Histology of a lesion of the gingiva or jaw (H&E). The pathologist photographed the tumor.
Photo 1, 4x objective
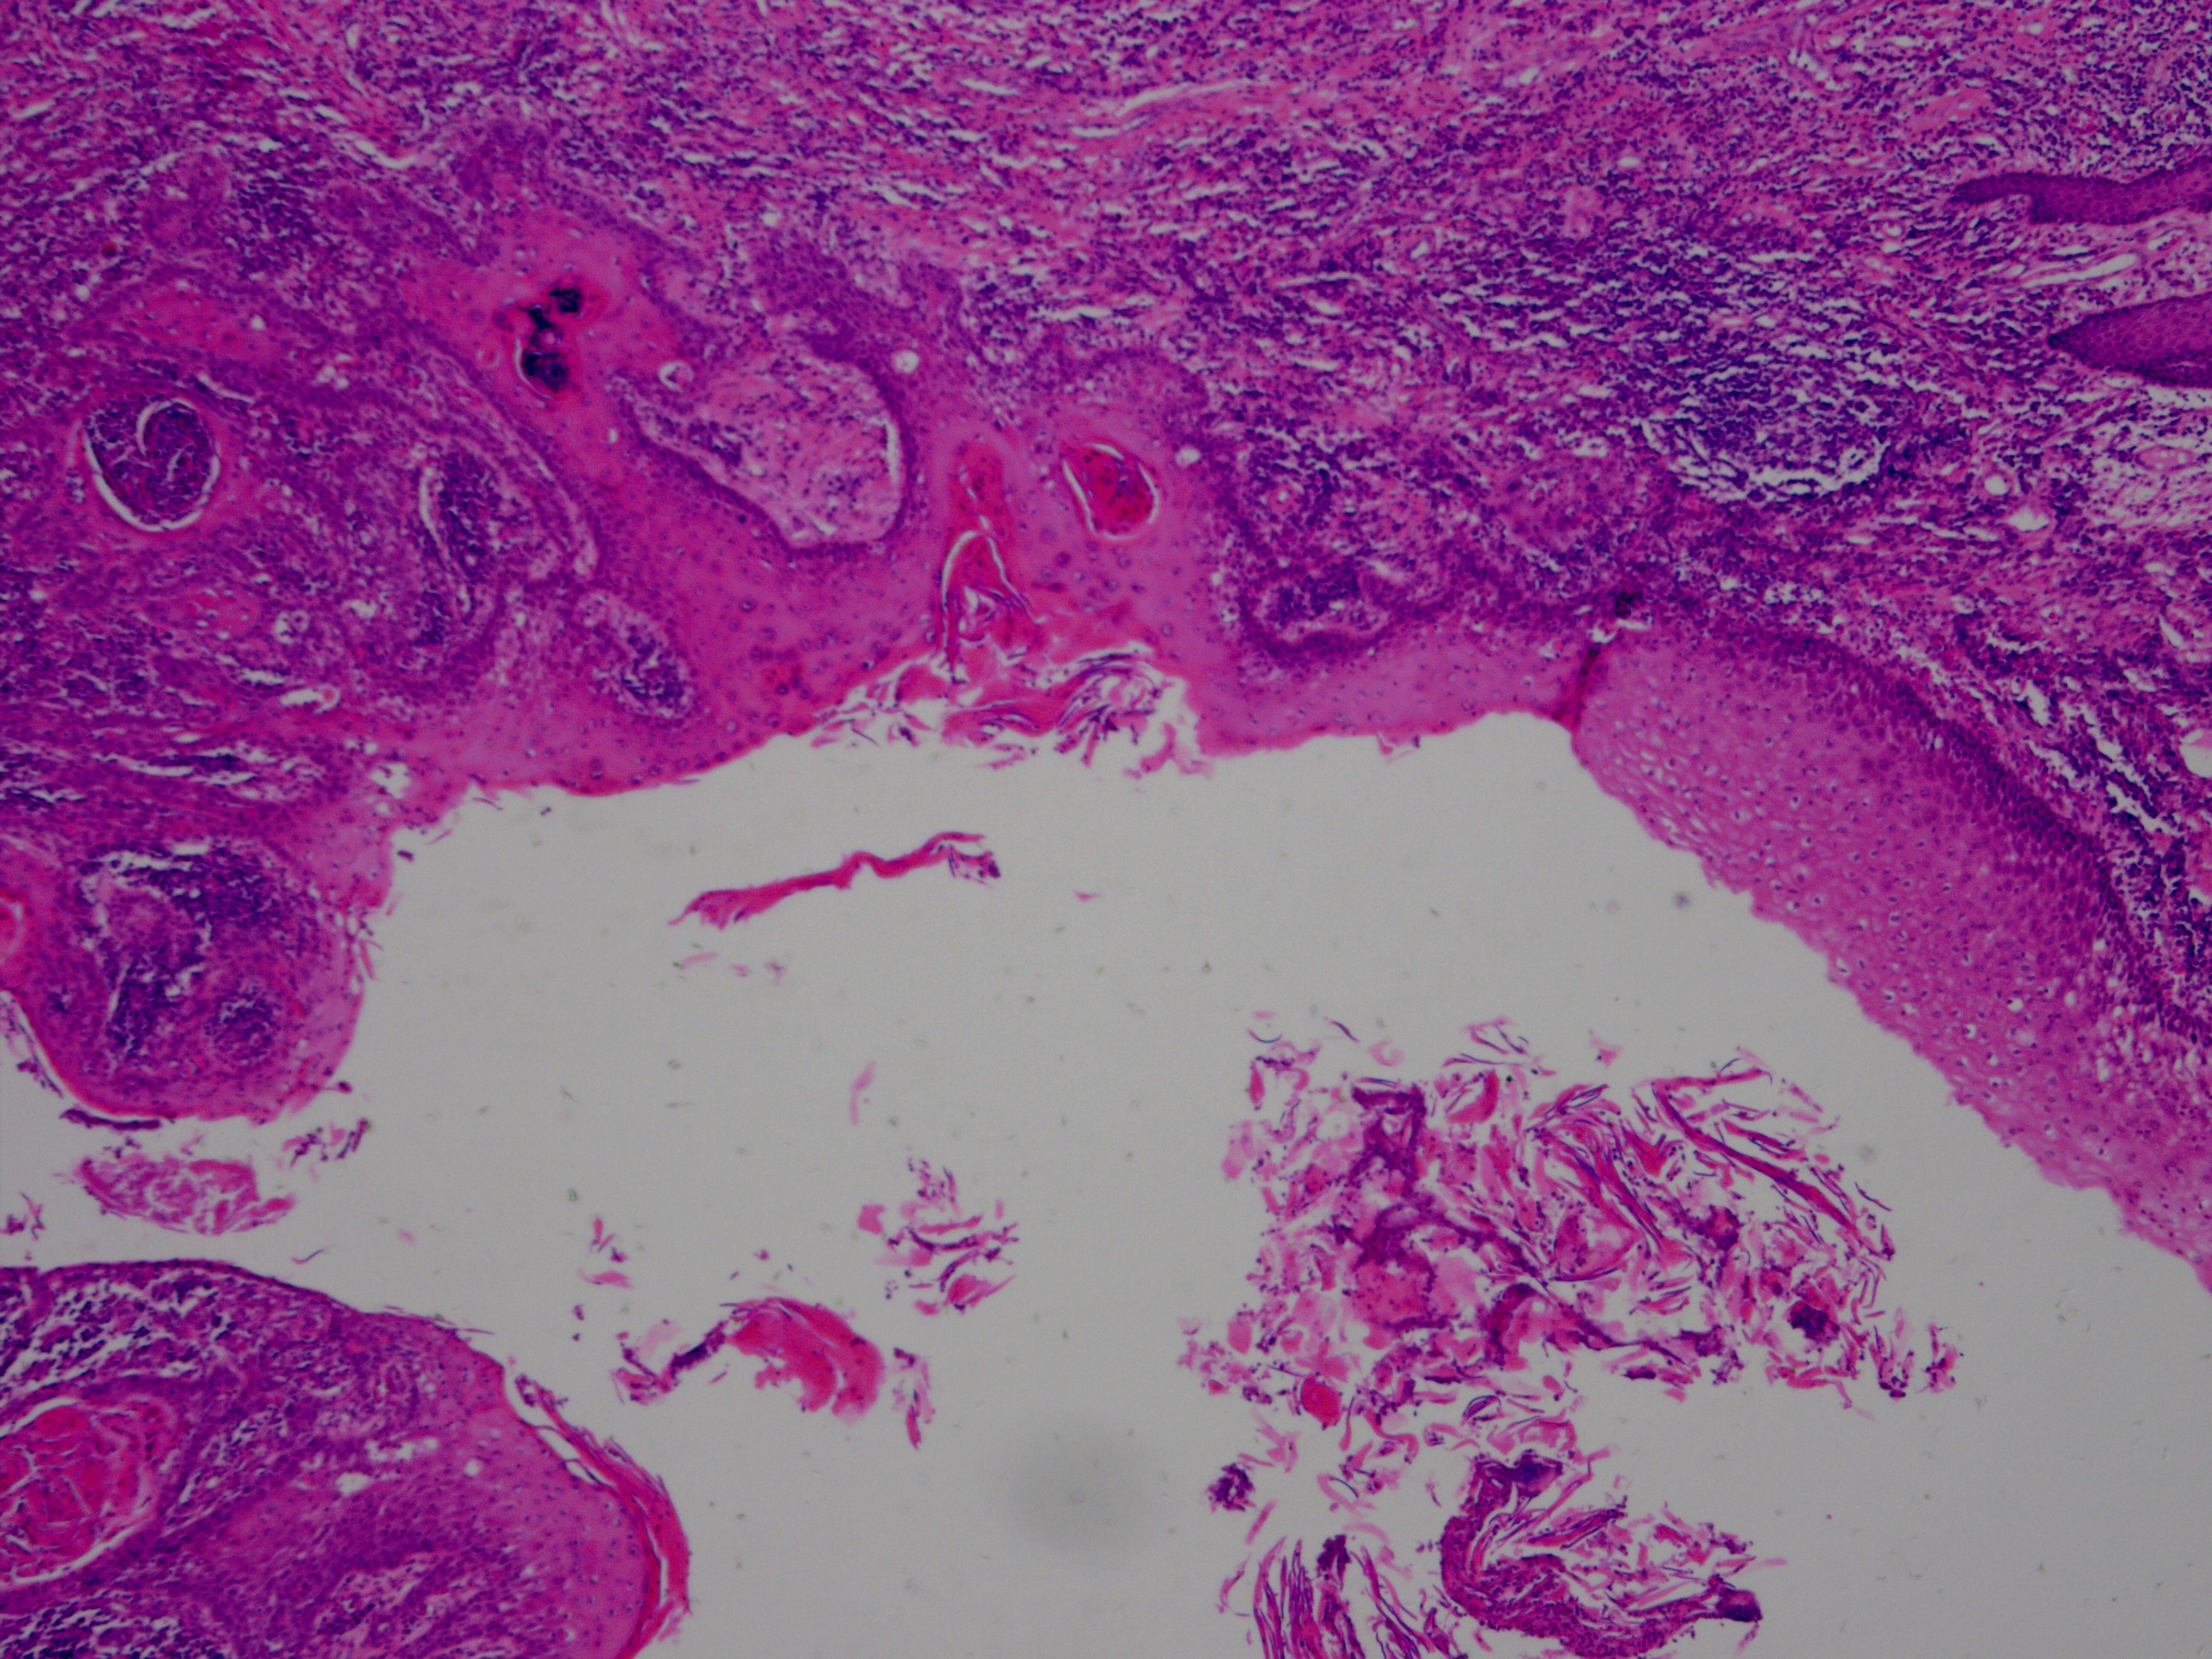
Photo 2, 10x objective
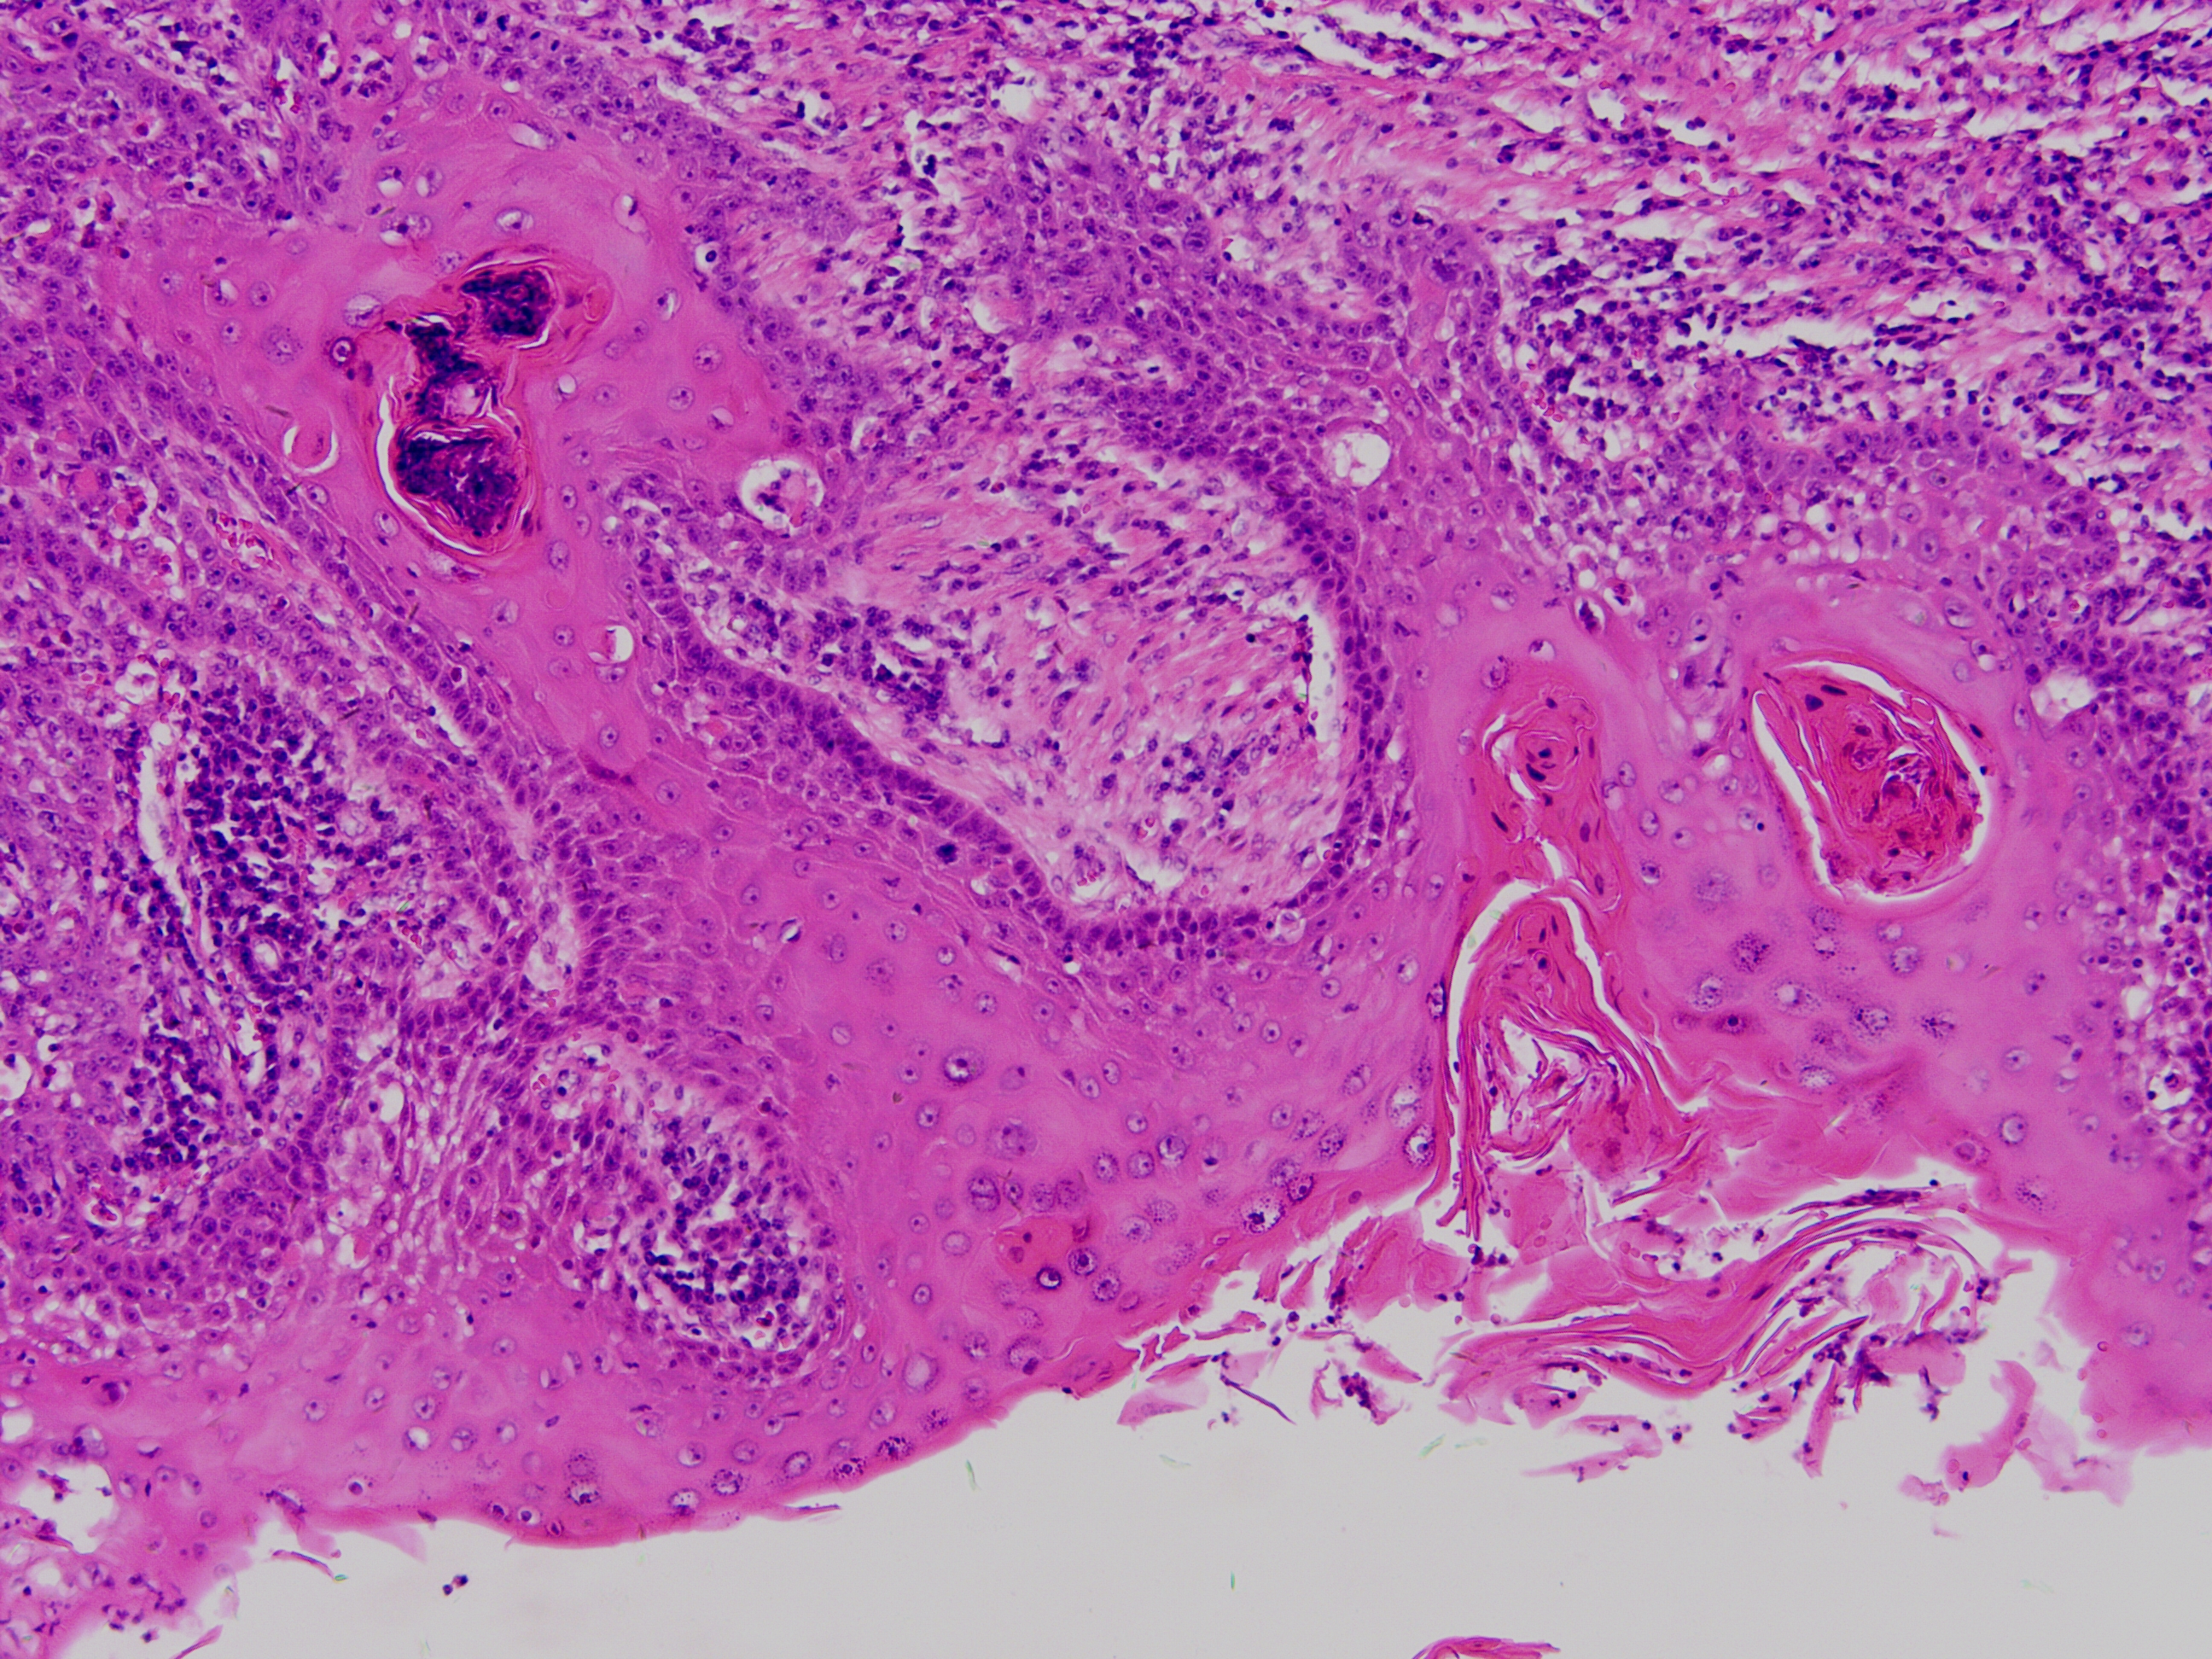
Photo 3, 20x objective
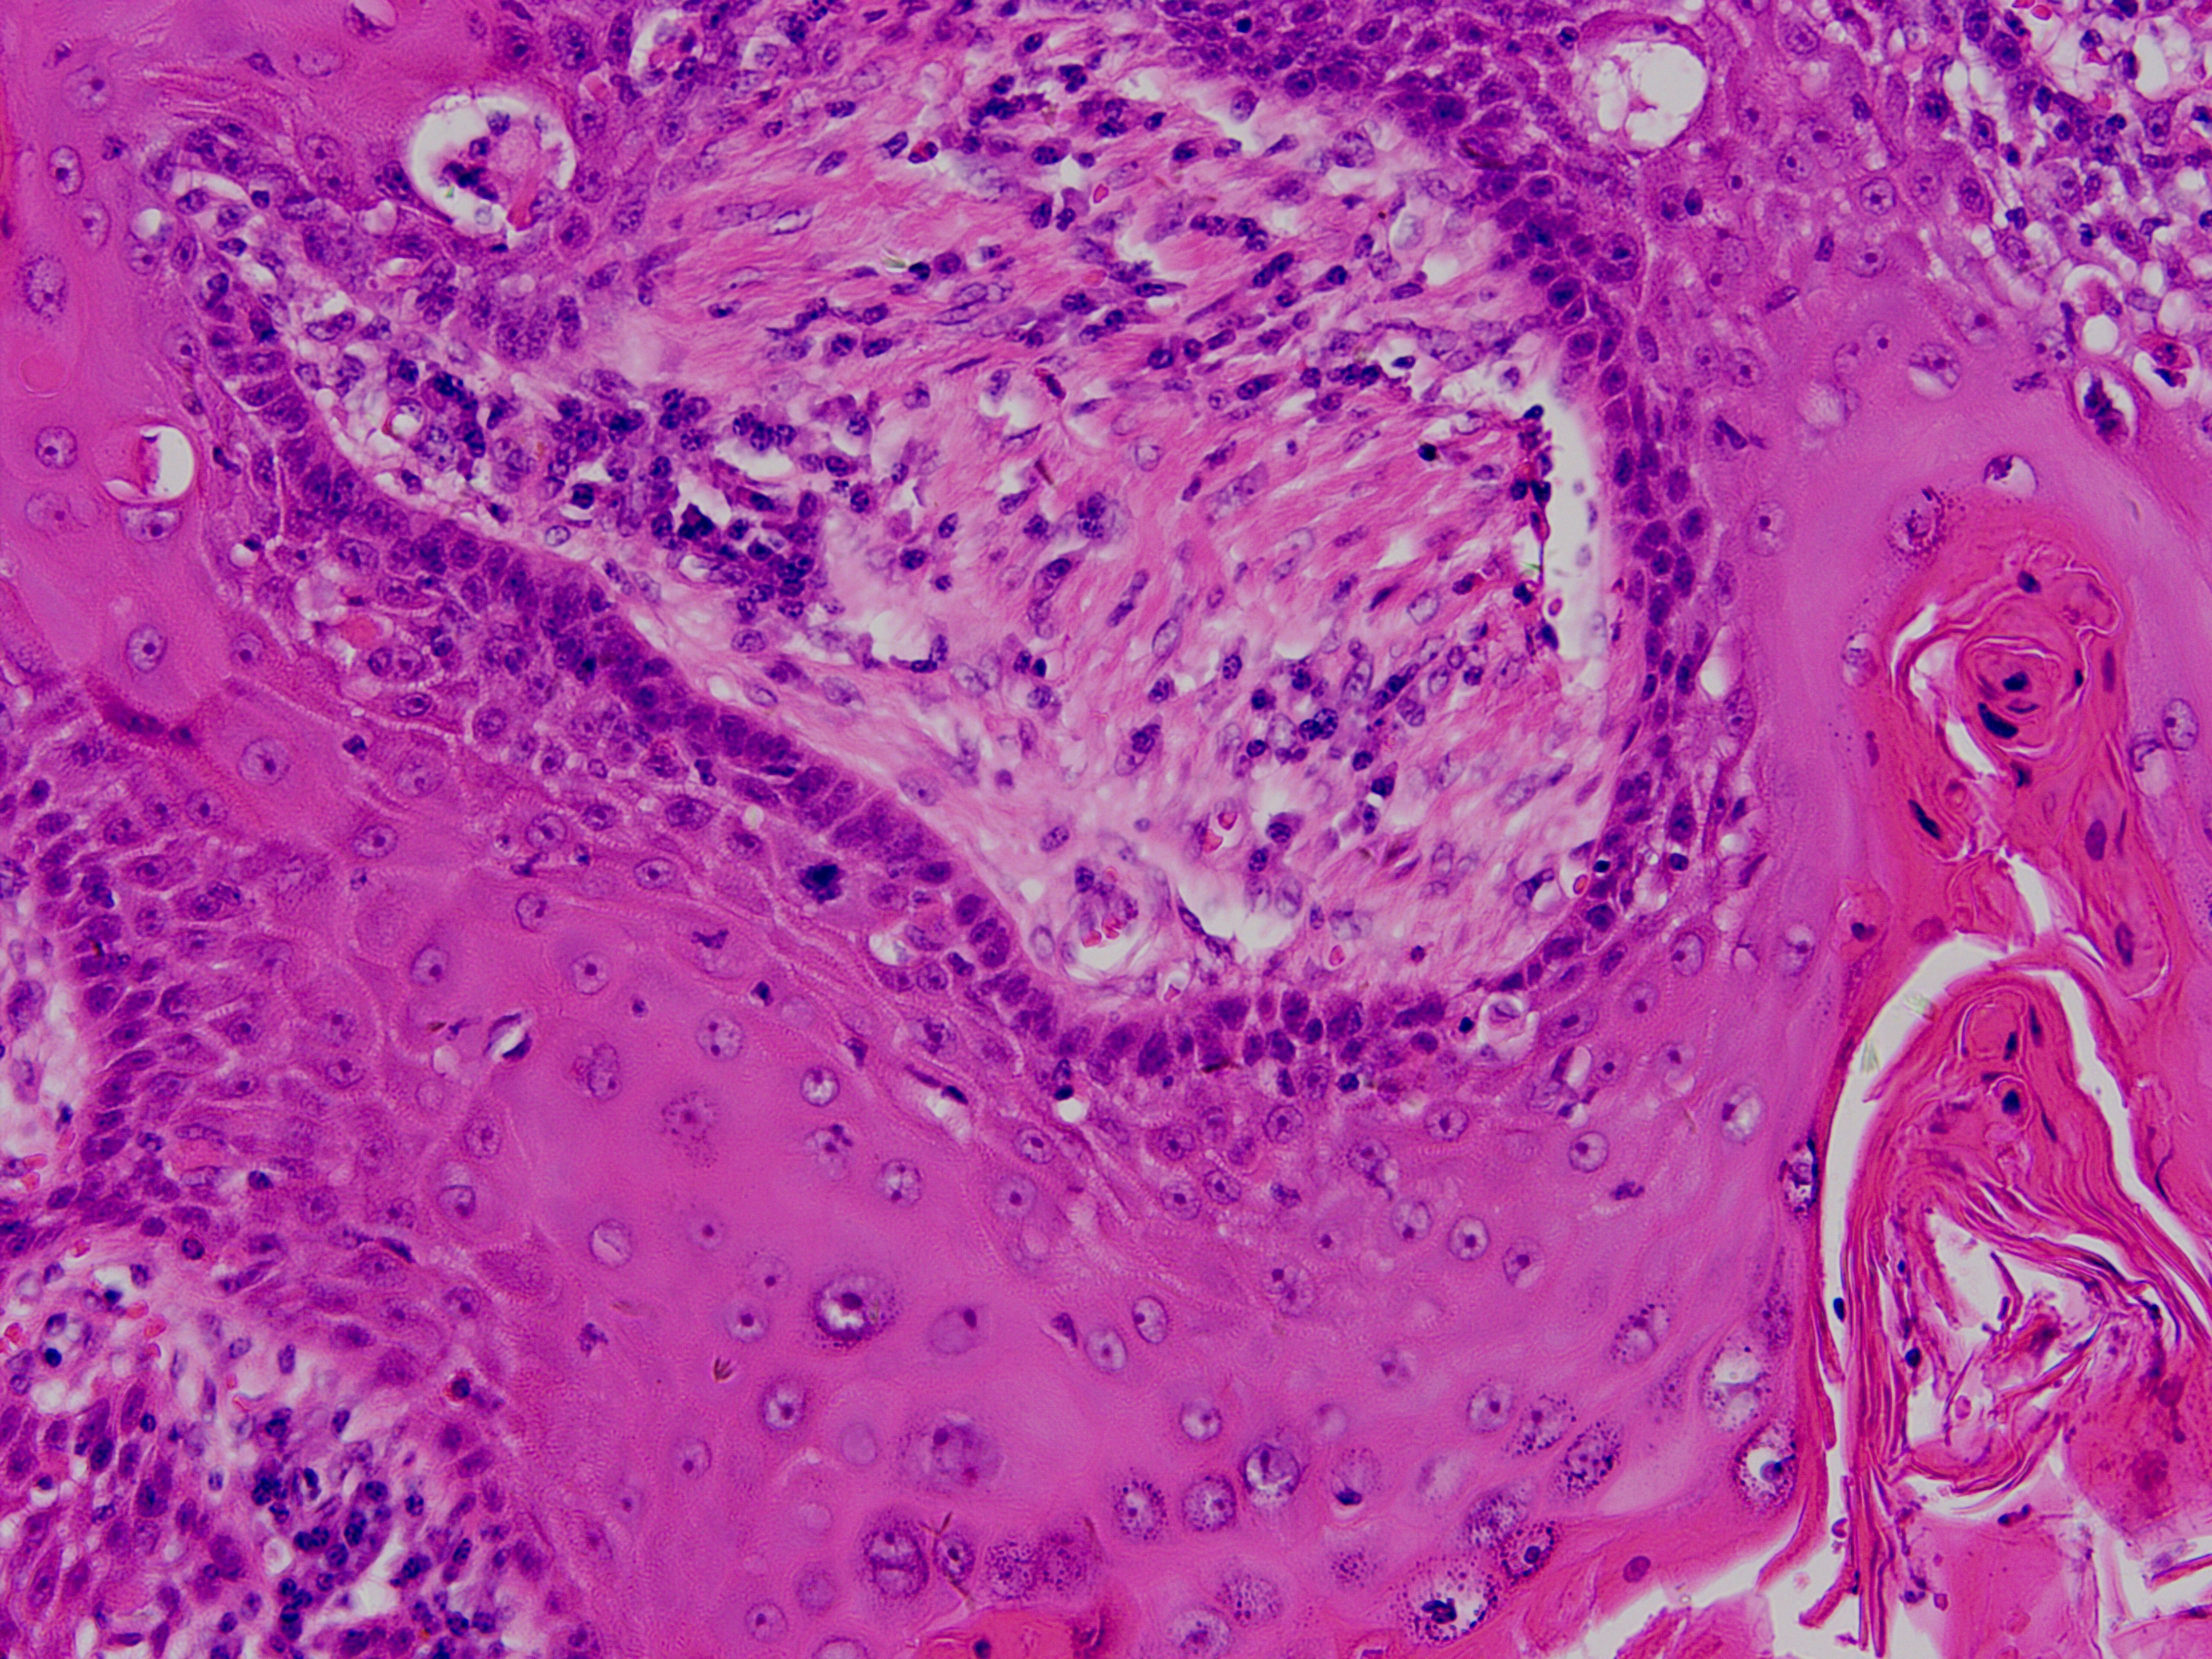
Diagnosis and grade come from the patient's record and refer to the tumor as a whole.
Pathology gave a diagnosis of well differentiated oral squamous cell carcinoma.